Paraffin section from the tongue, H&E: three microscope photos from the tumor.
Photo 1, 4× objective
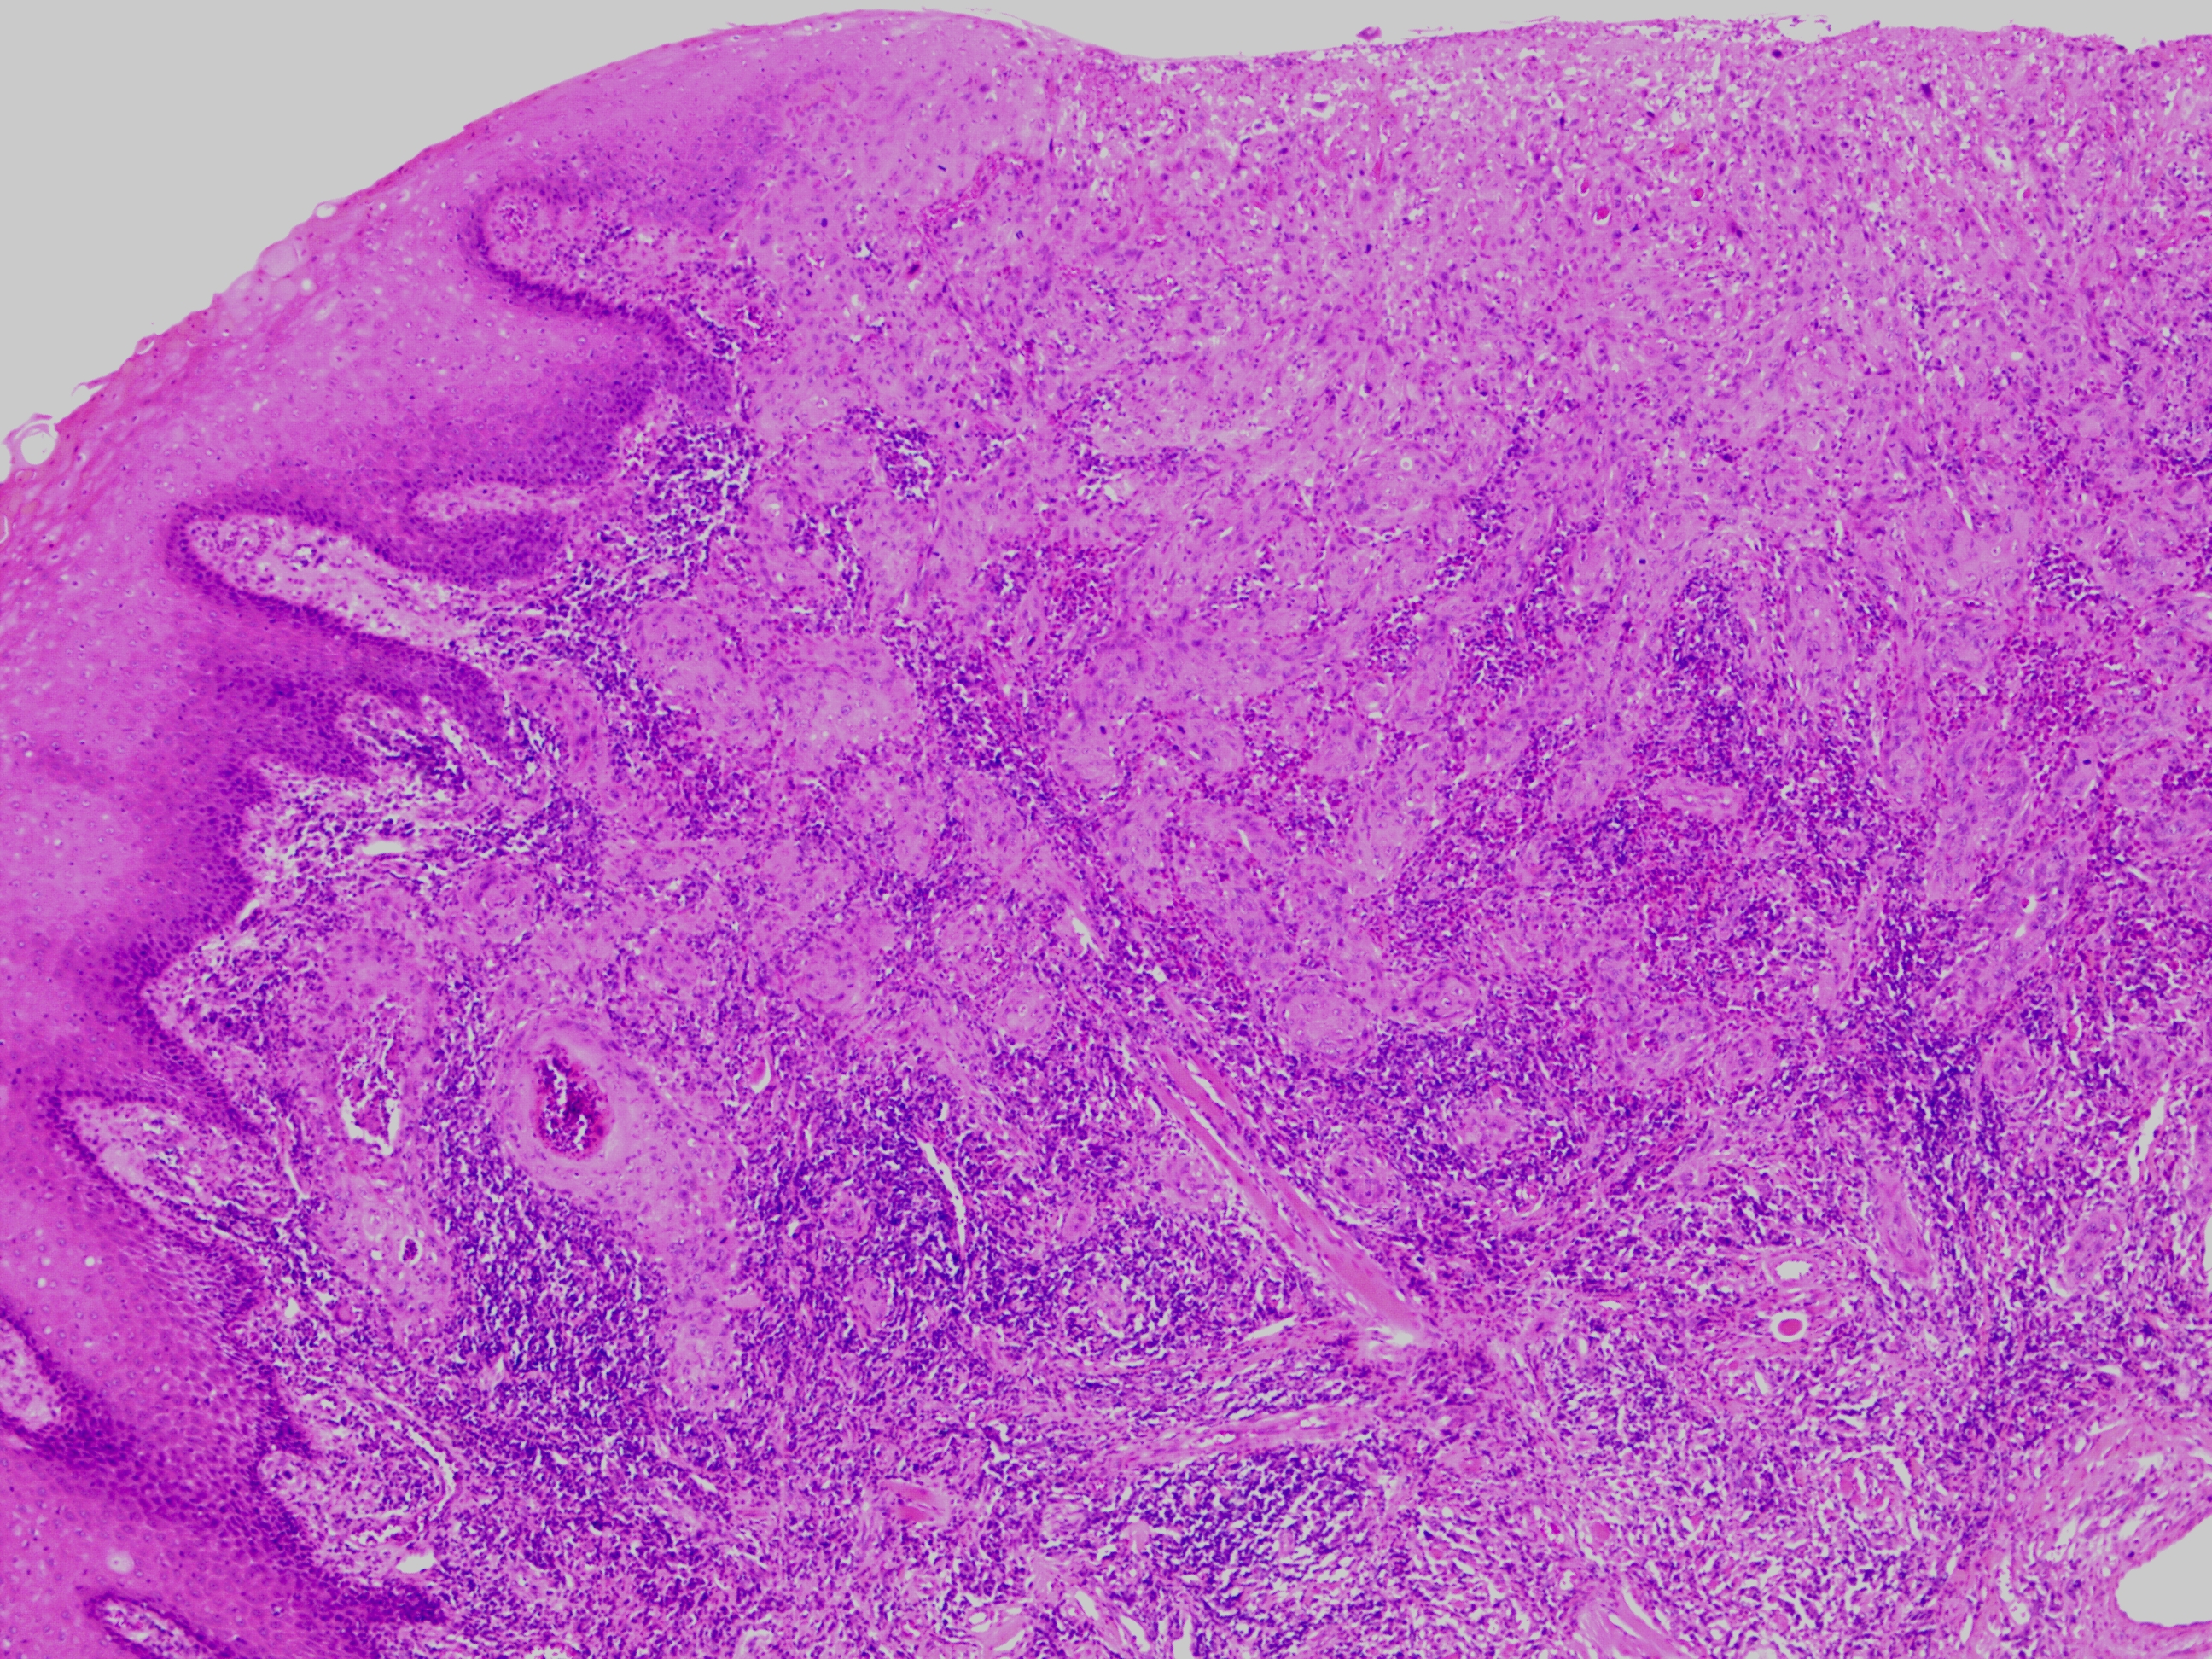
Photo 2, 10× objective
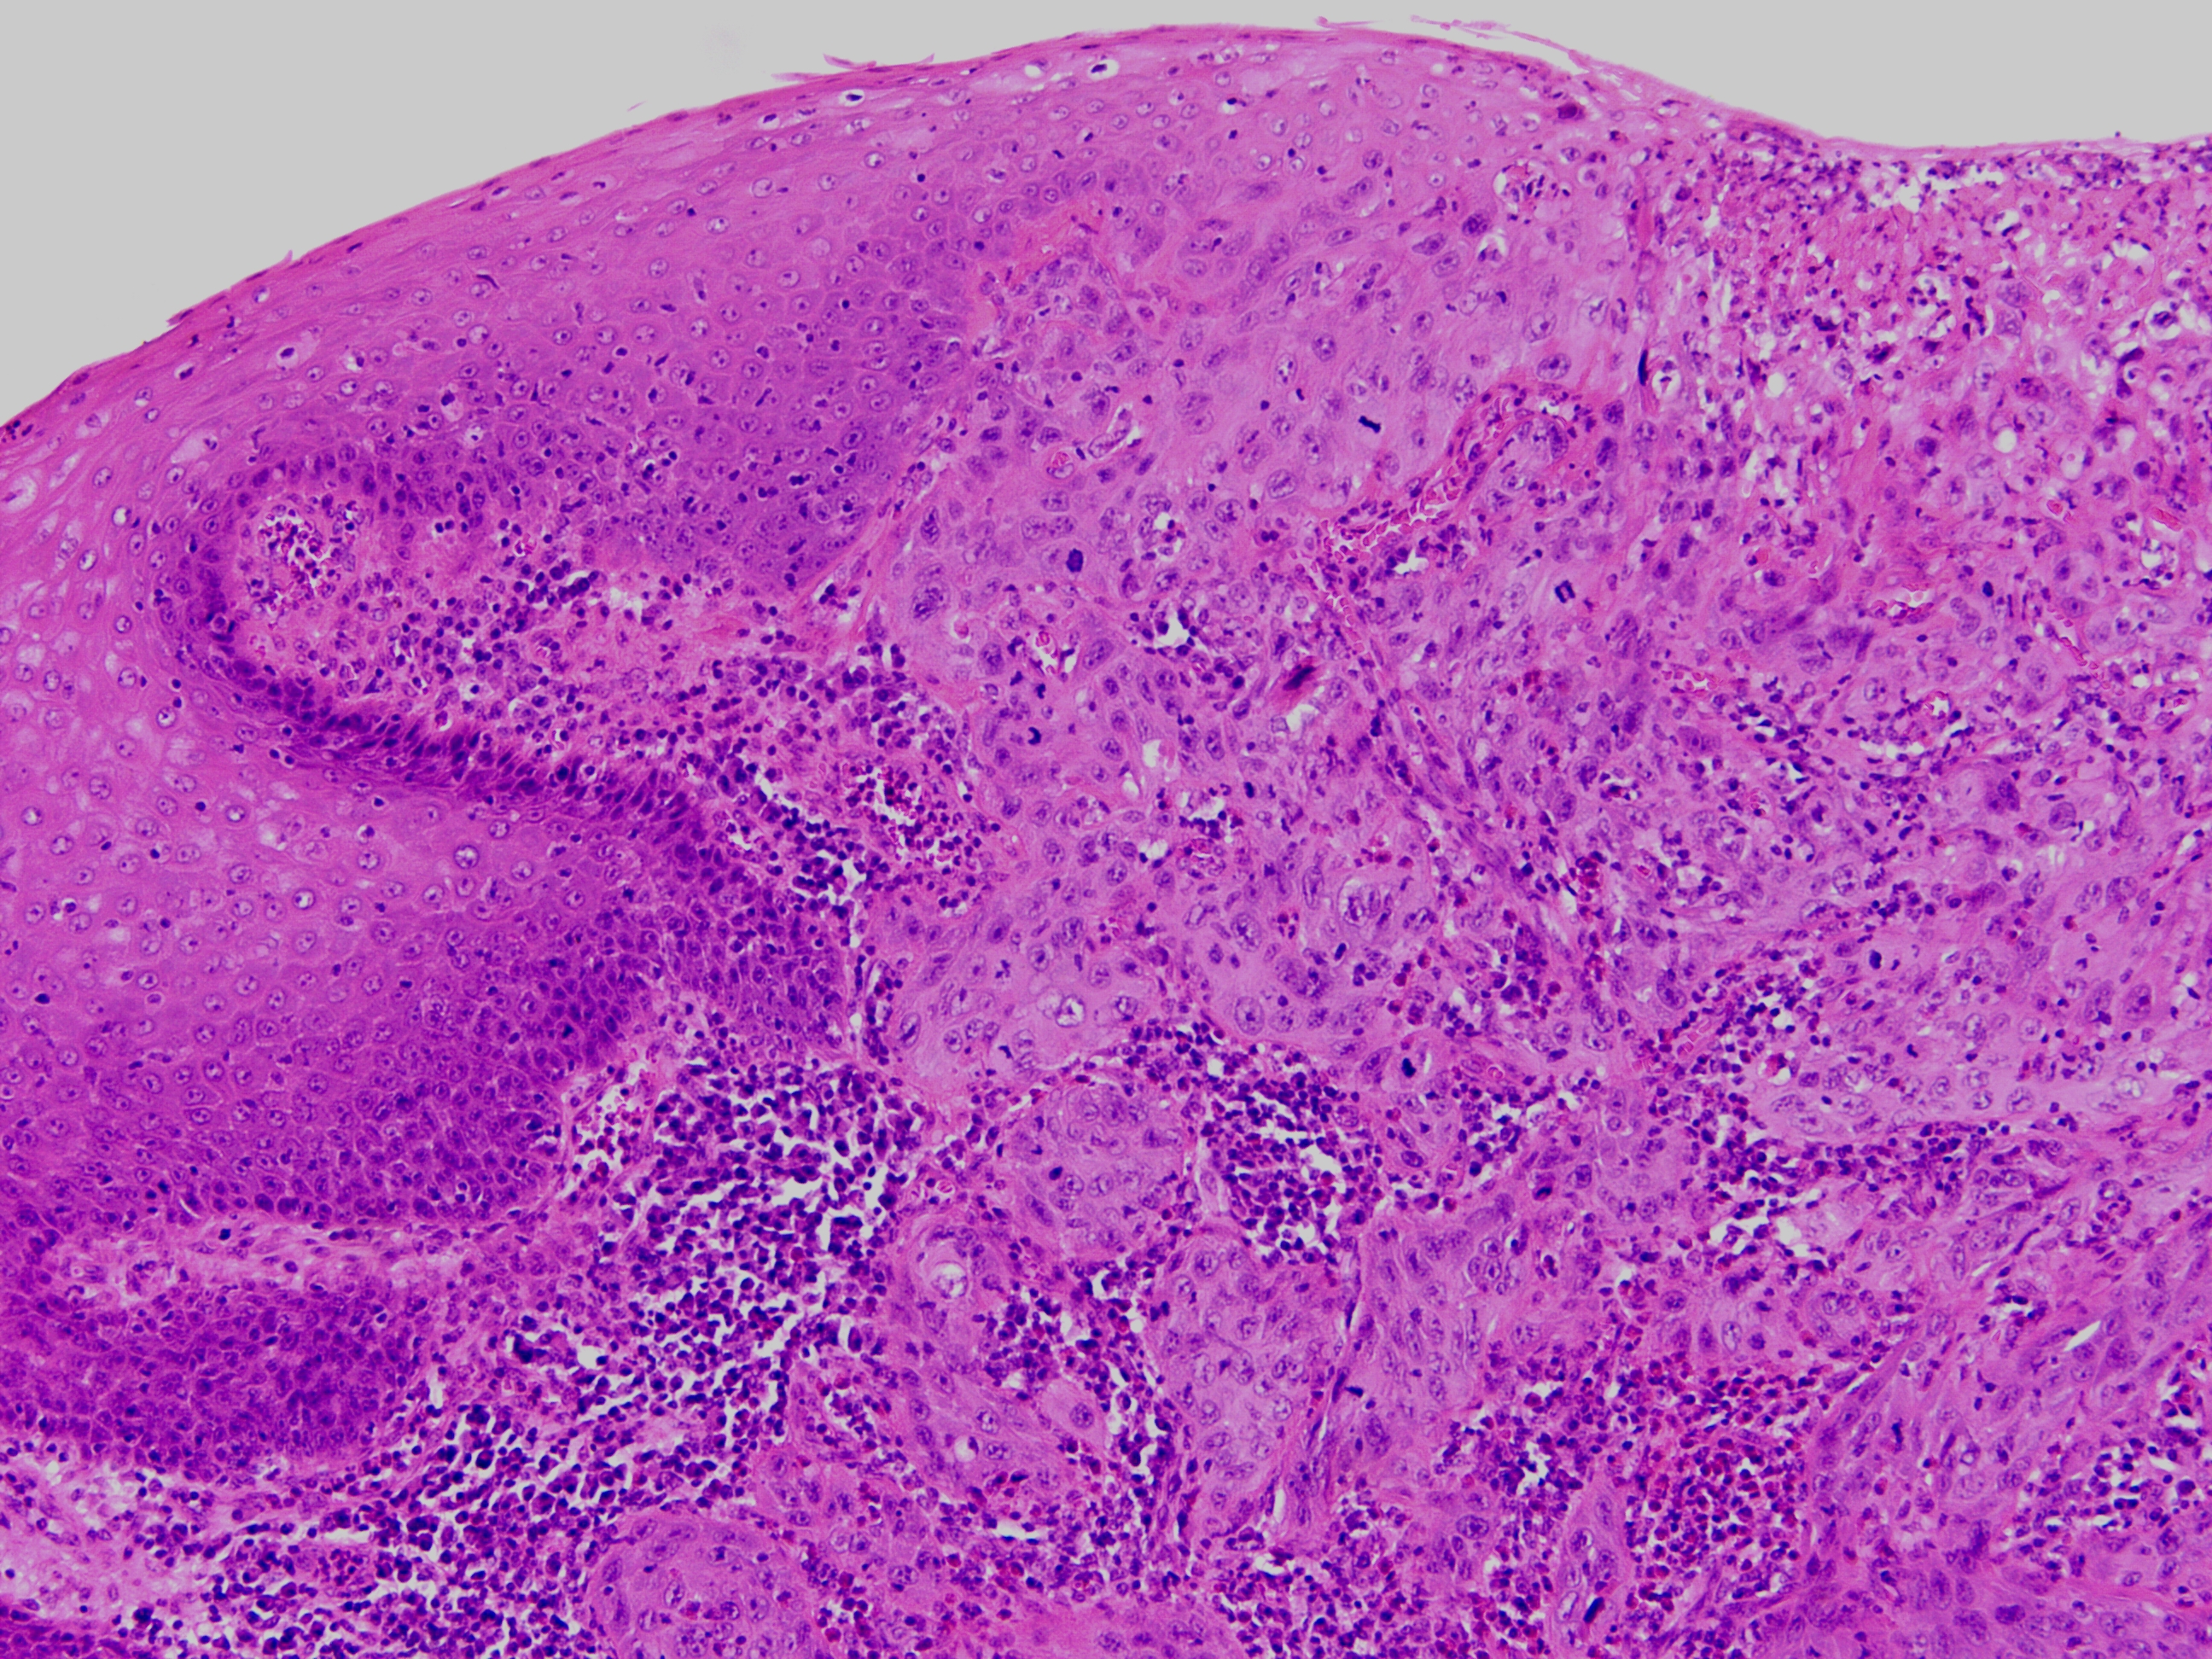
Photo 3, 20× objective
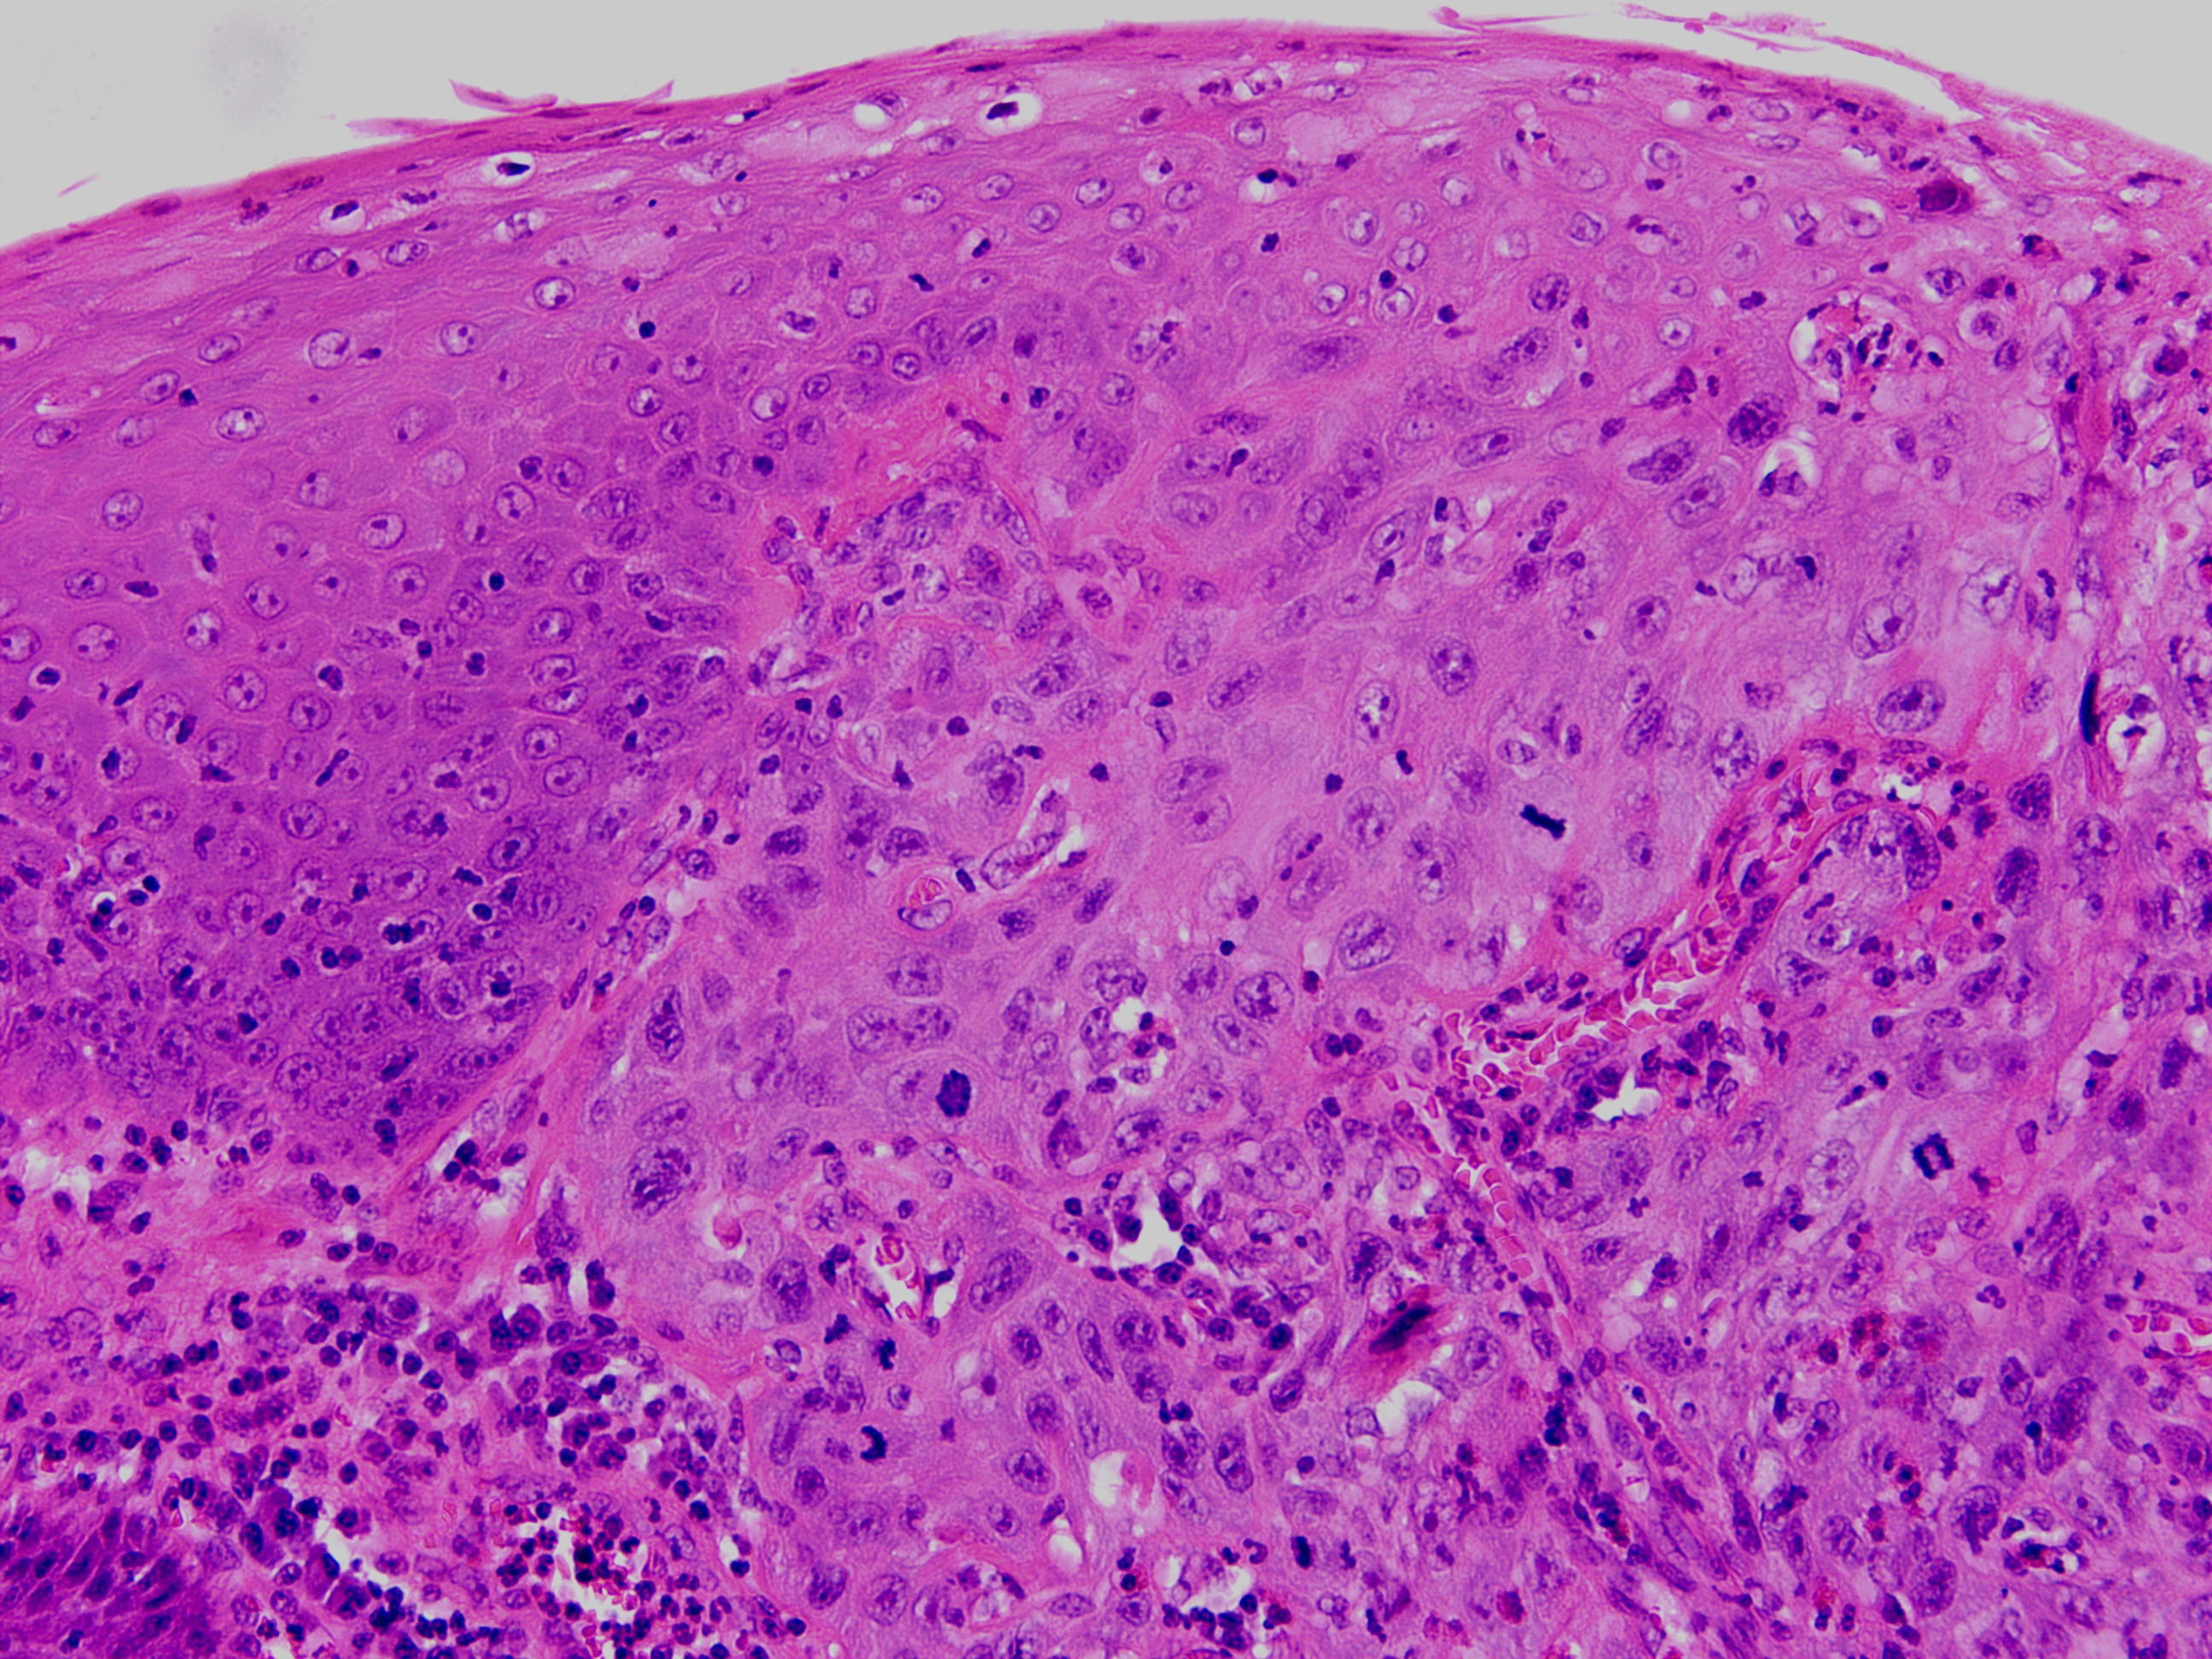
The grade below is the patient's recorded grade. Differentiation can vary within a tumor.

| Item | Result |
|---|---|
| Diagnosis | oral squamous cell carcinoma |
| Differentiation | moderately differentiated |